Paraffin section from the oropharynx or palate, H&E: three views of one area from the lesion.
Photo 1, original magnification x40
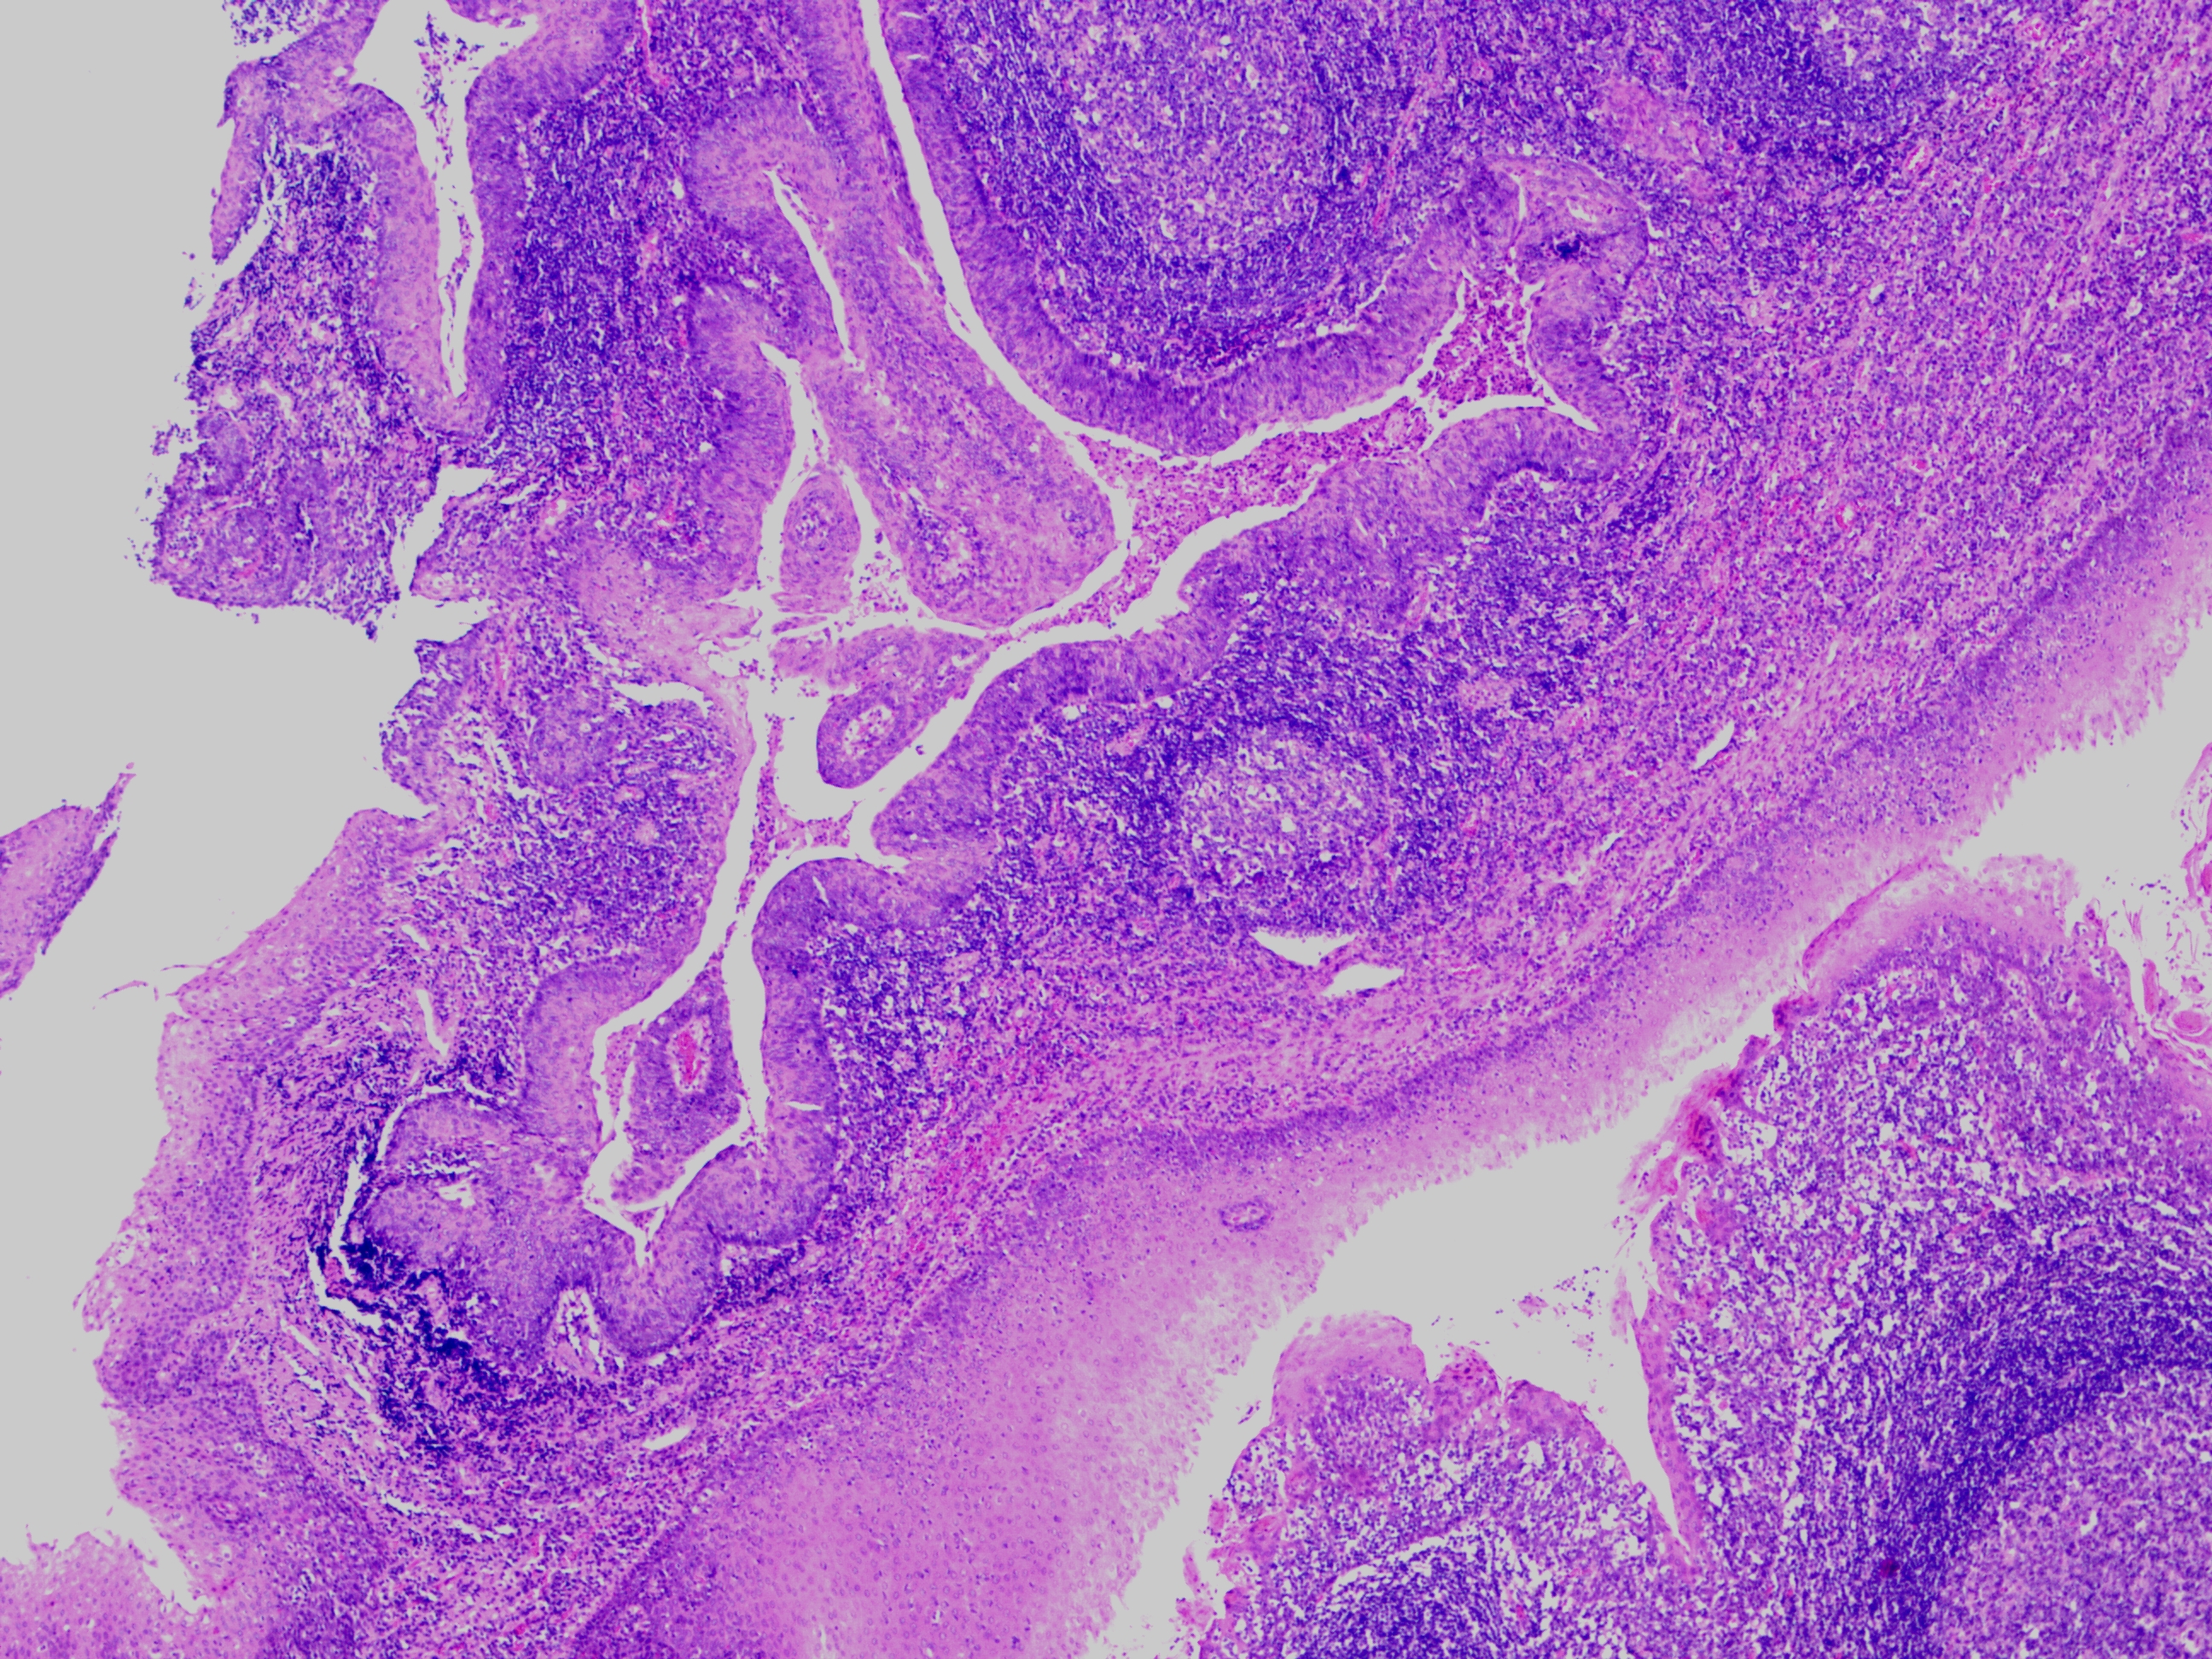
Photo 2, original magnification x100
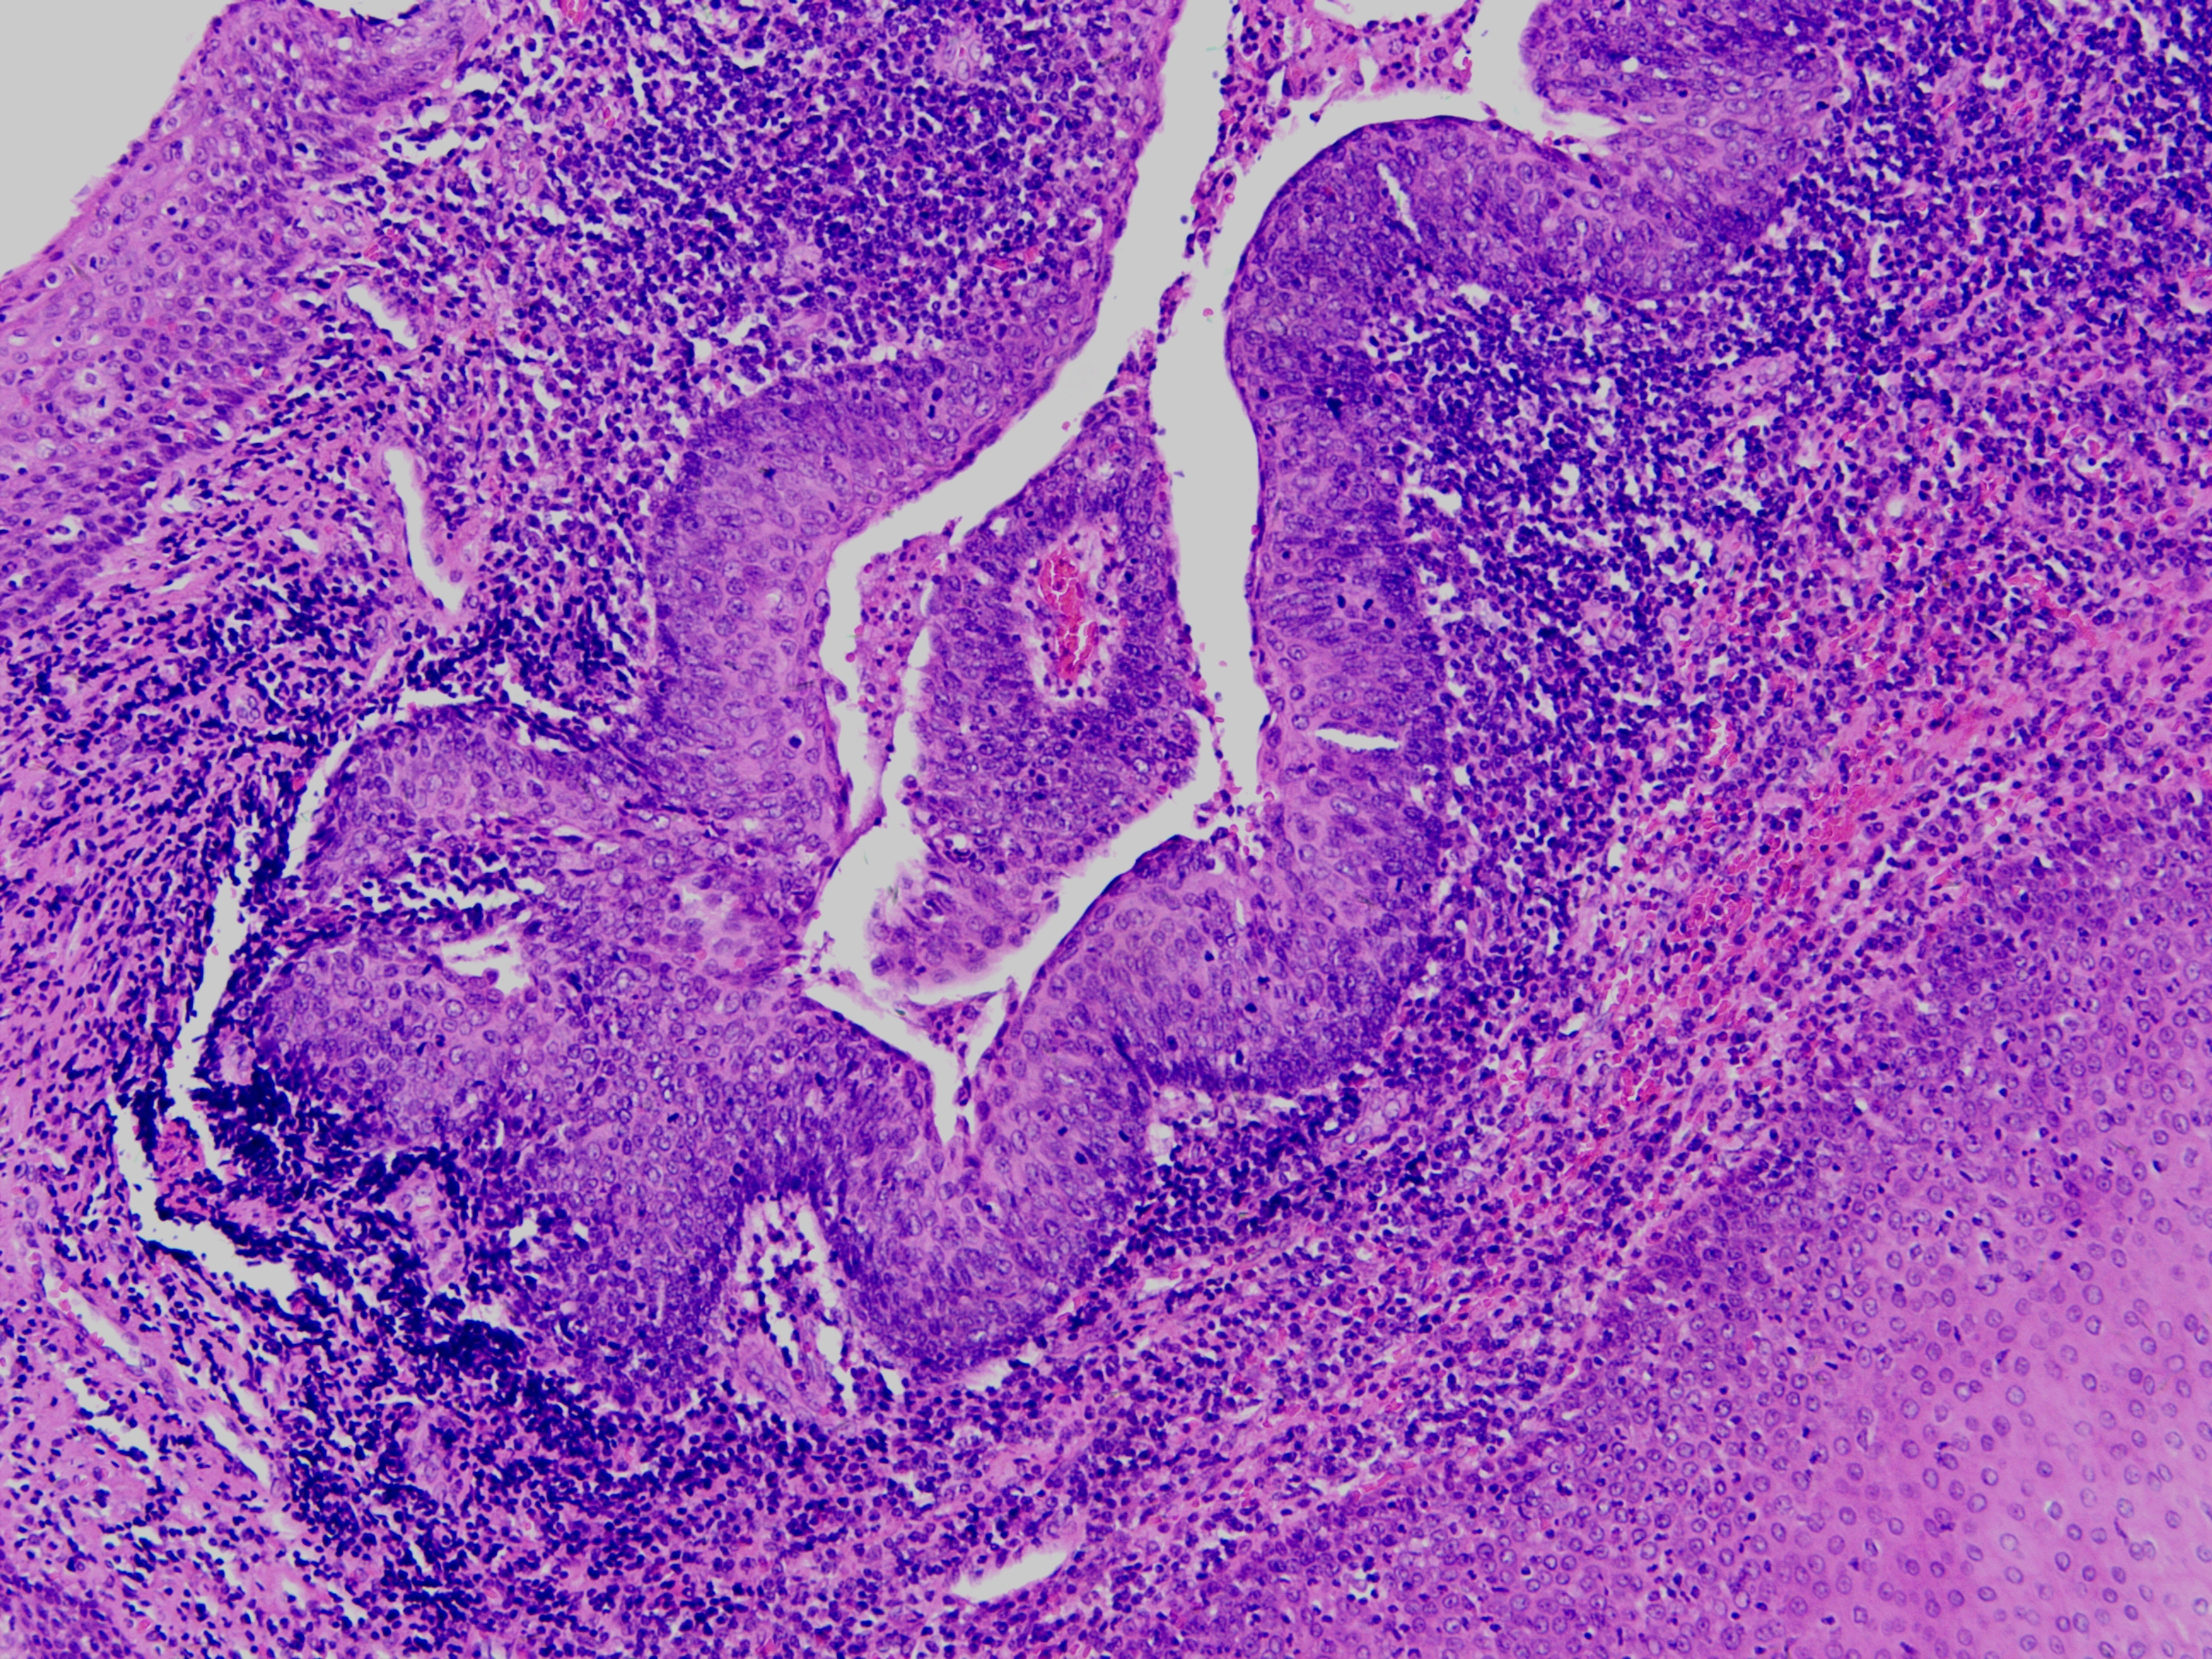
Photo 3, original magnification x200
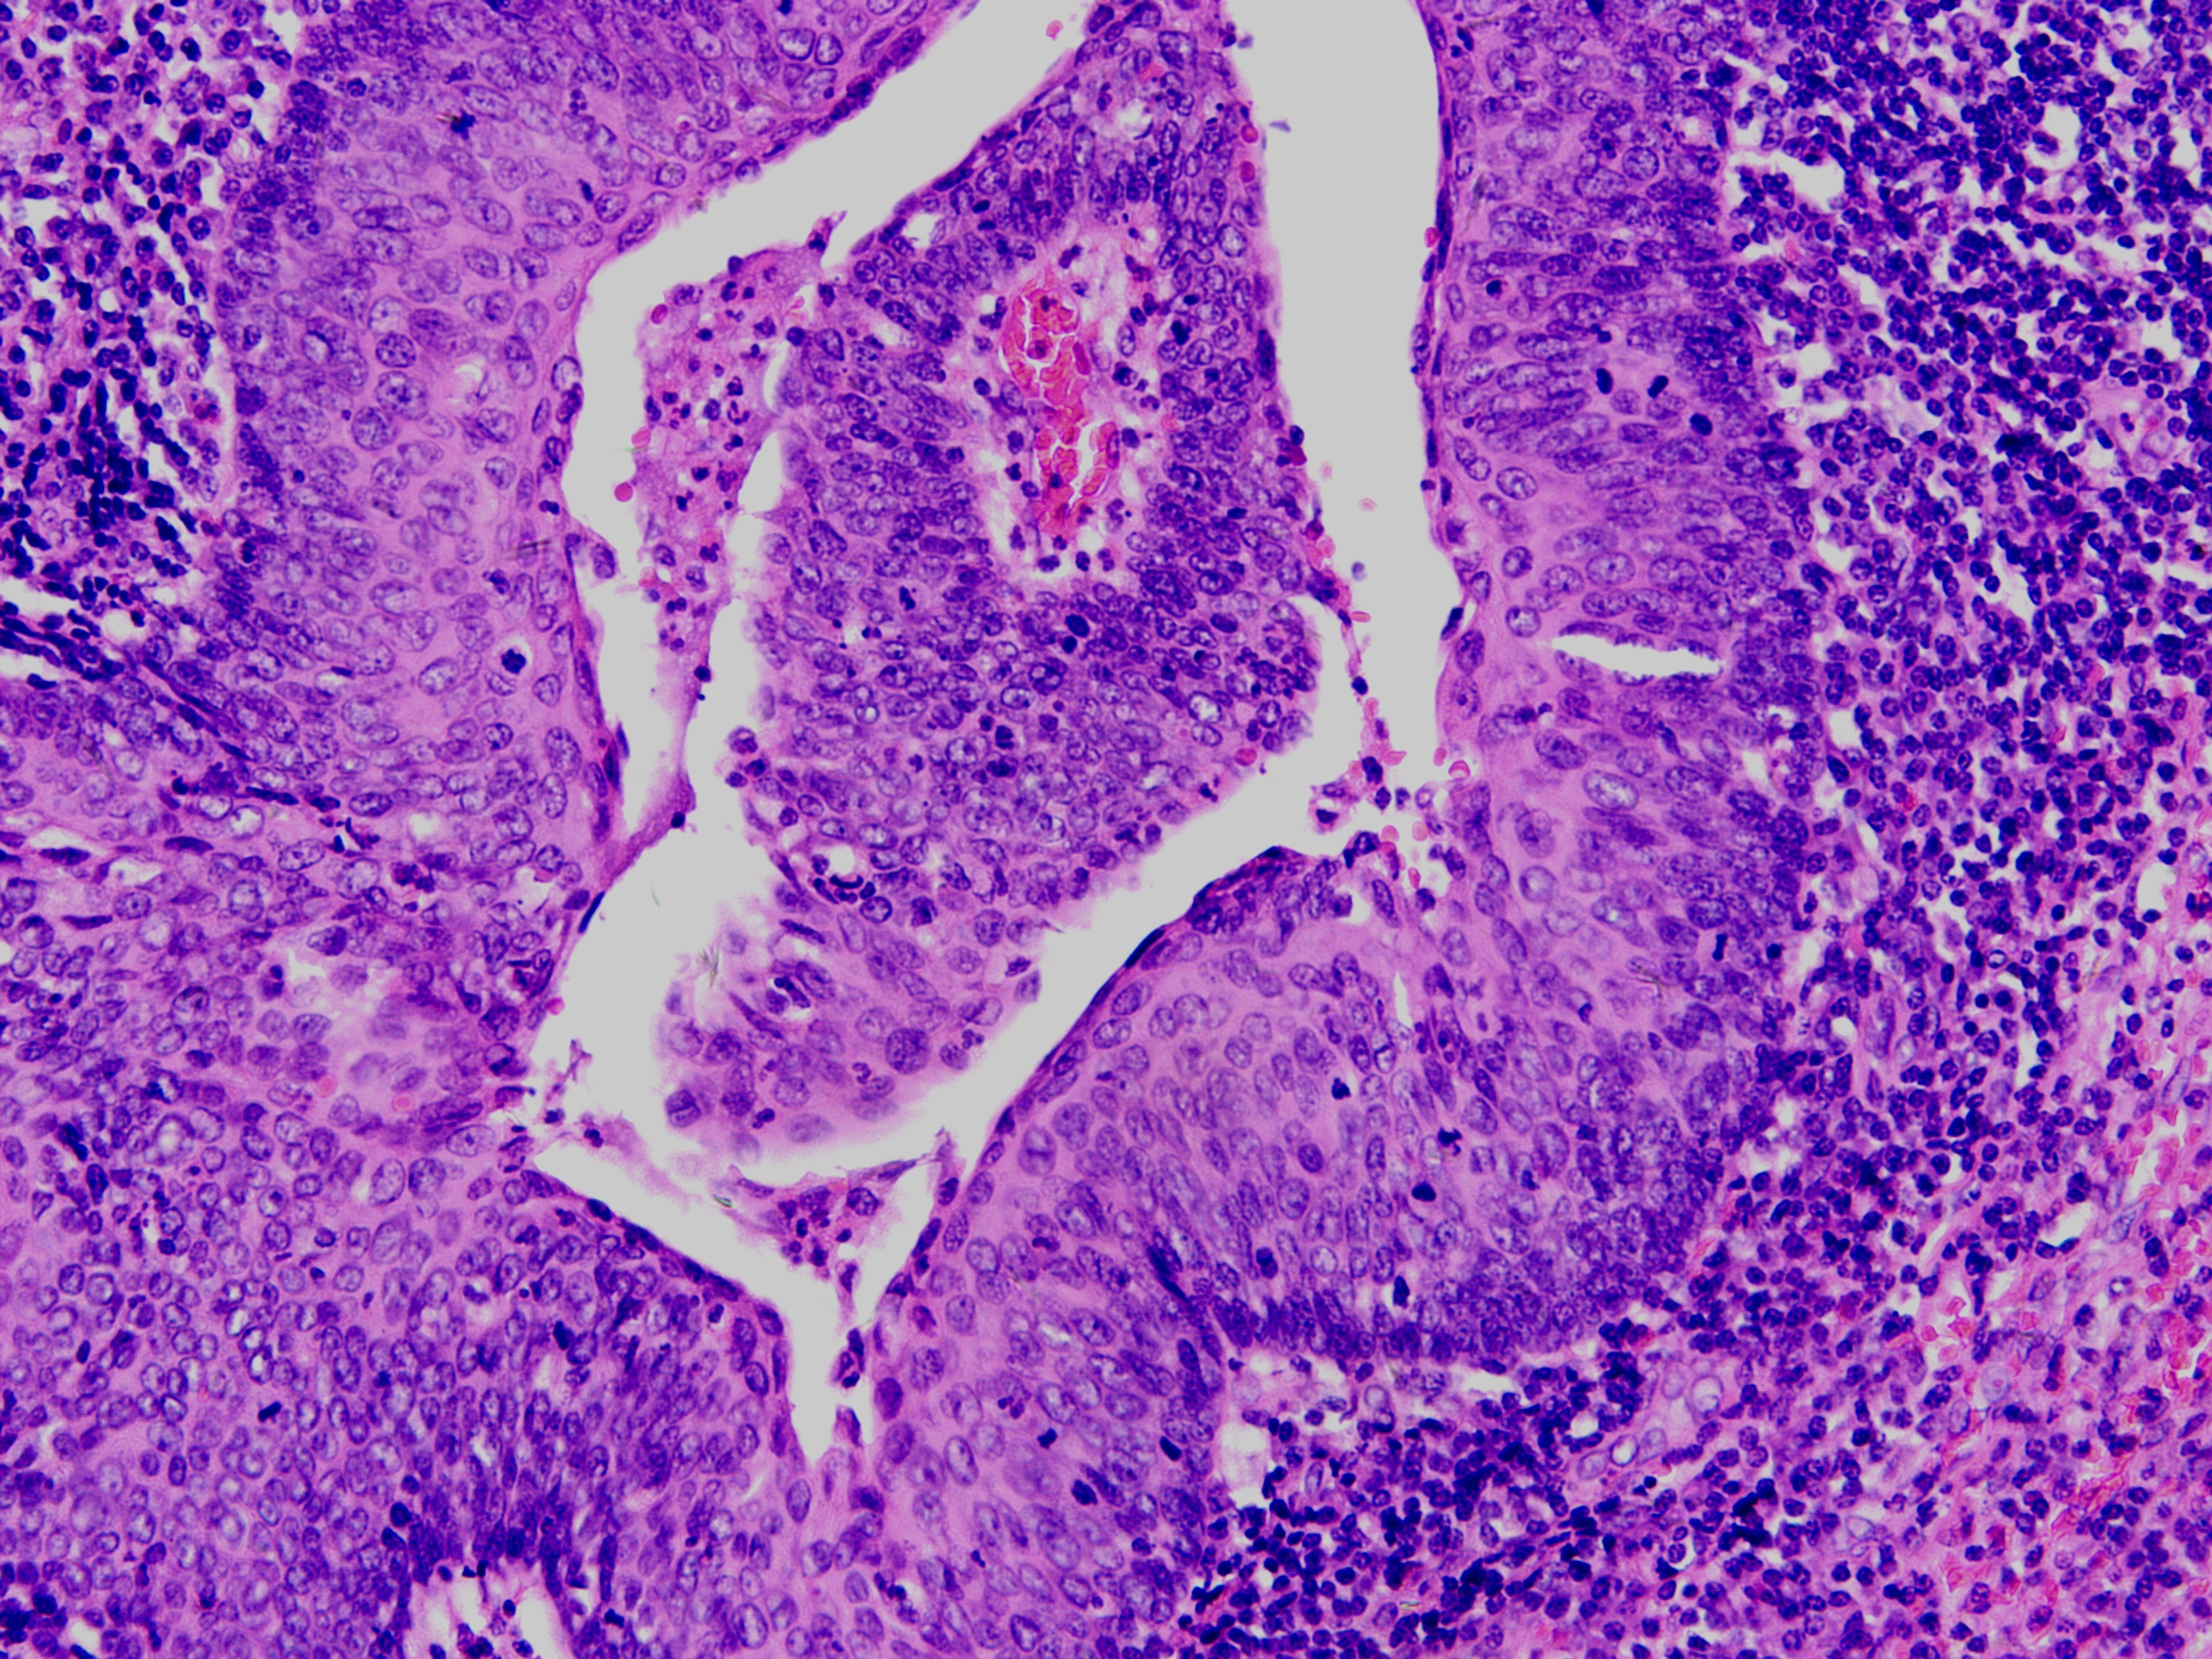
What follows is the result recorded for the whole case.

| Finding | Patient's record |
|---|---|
| Diagnosis | squamous cell carcinoma |
| Histologic grade | poorly differentiated |